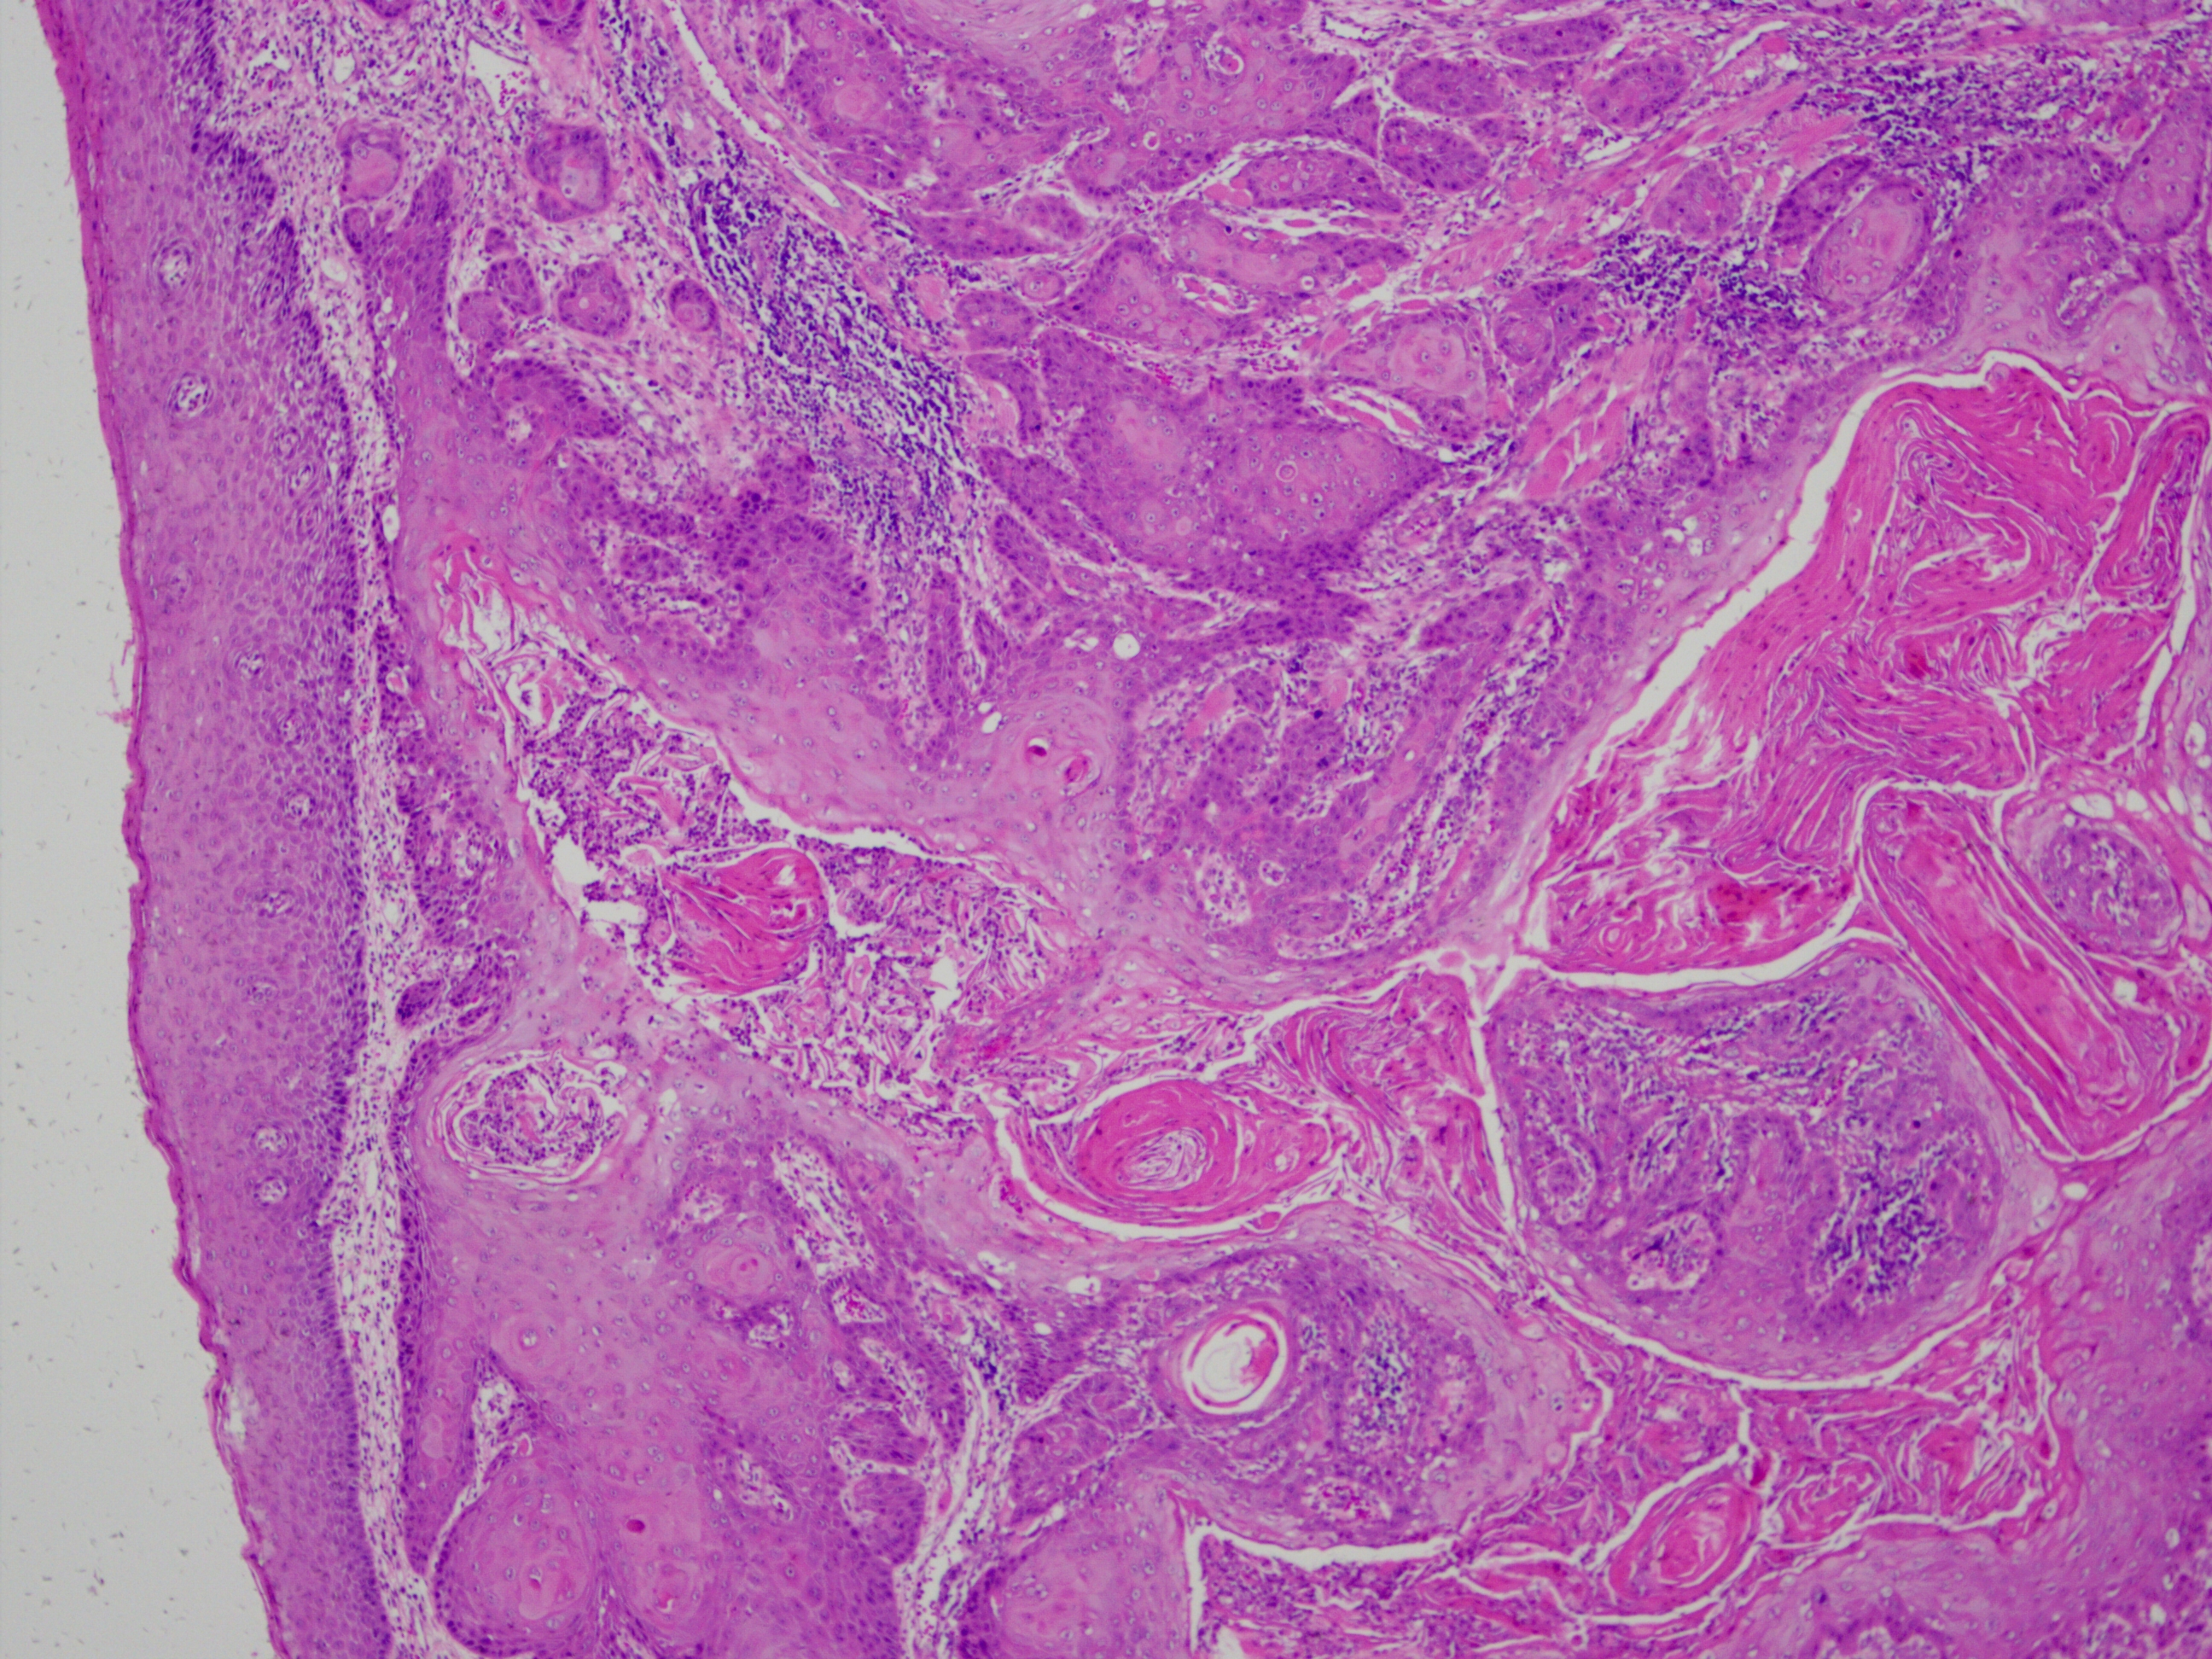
Figure 1. H&E, original magnification ×40.
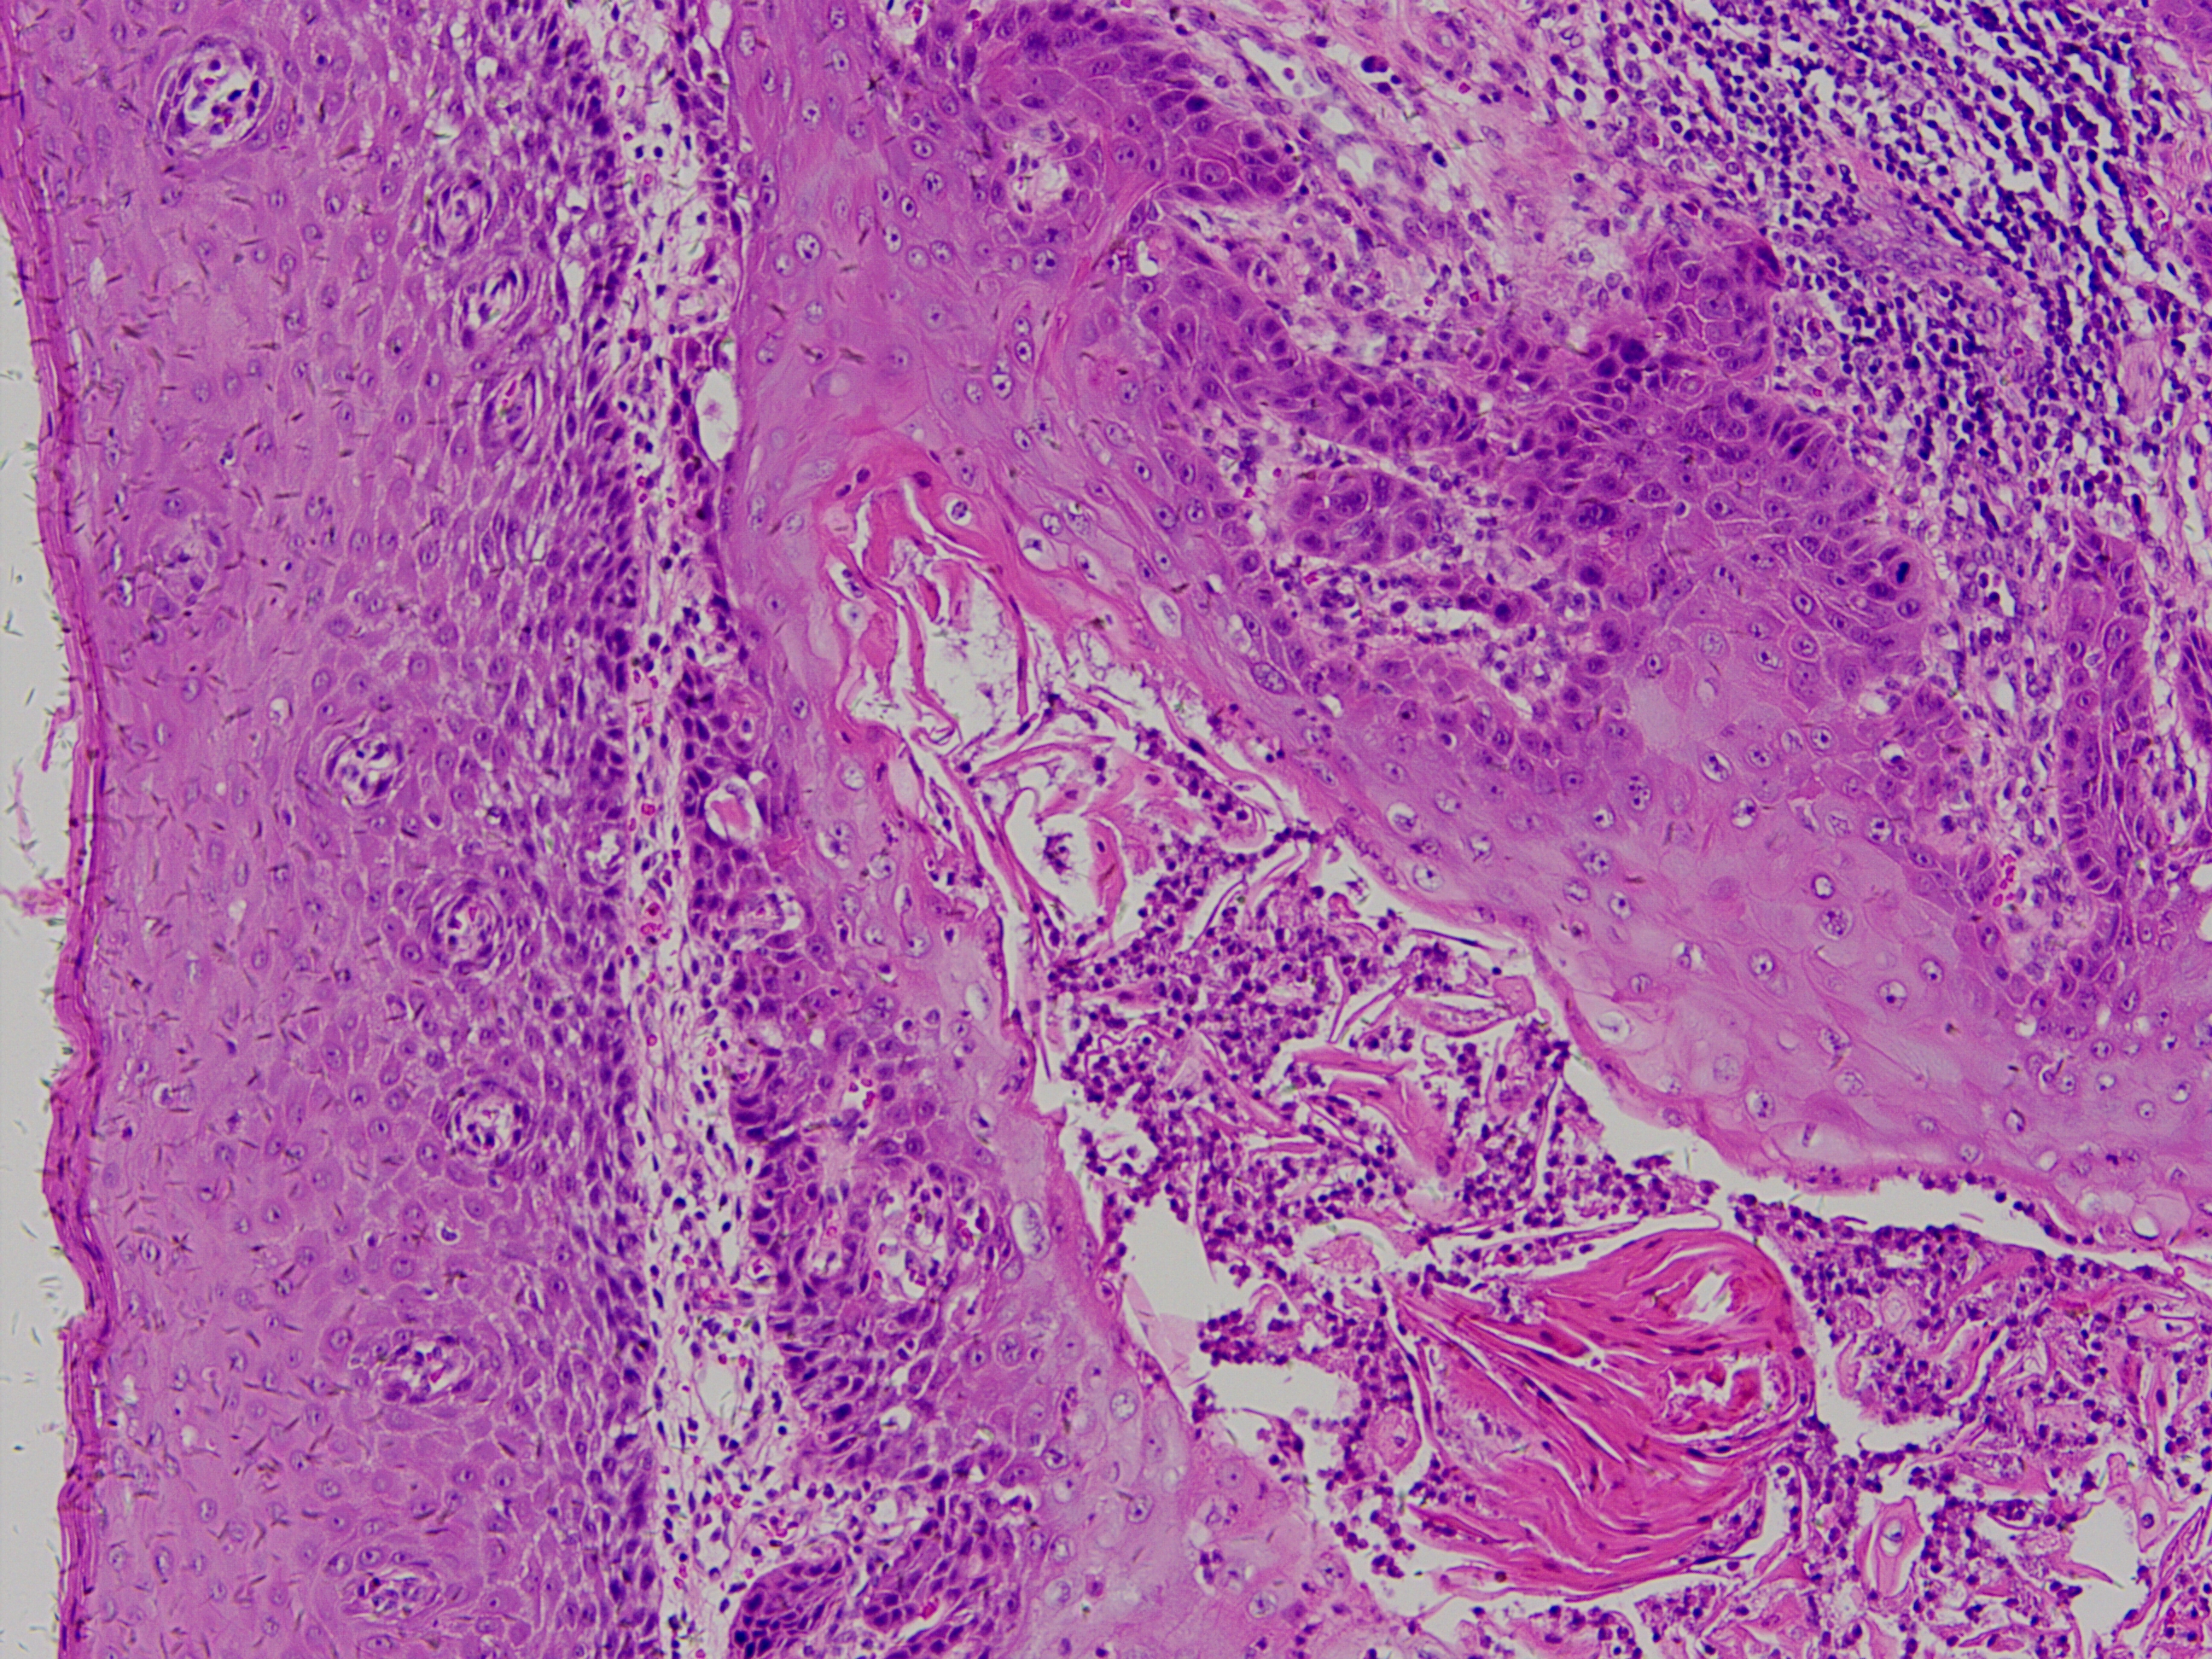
Figure 2. H&E, original magnification ×100.
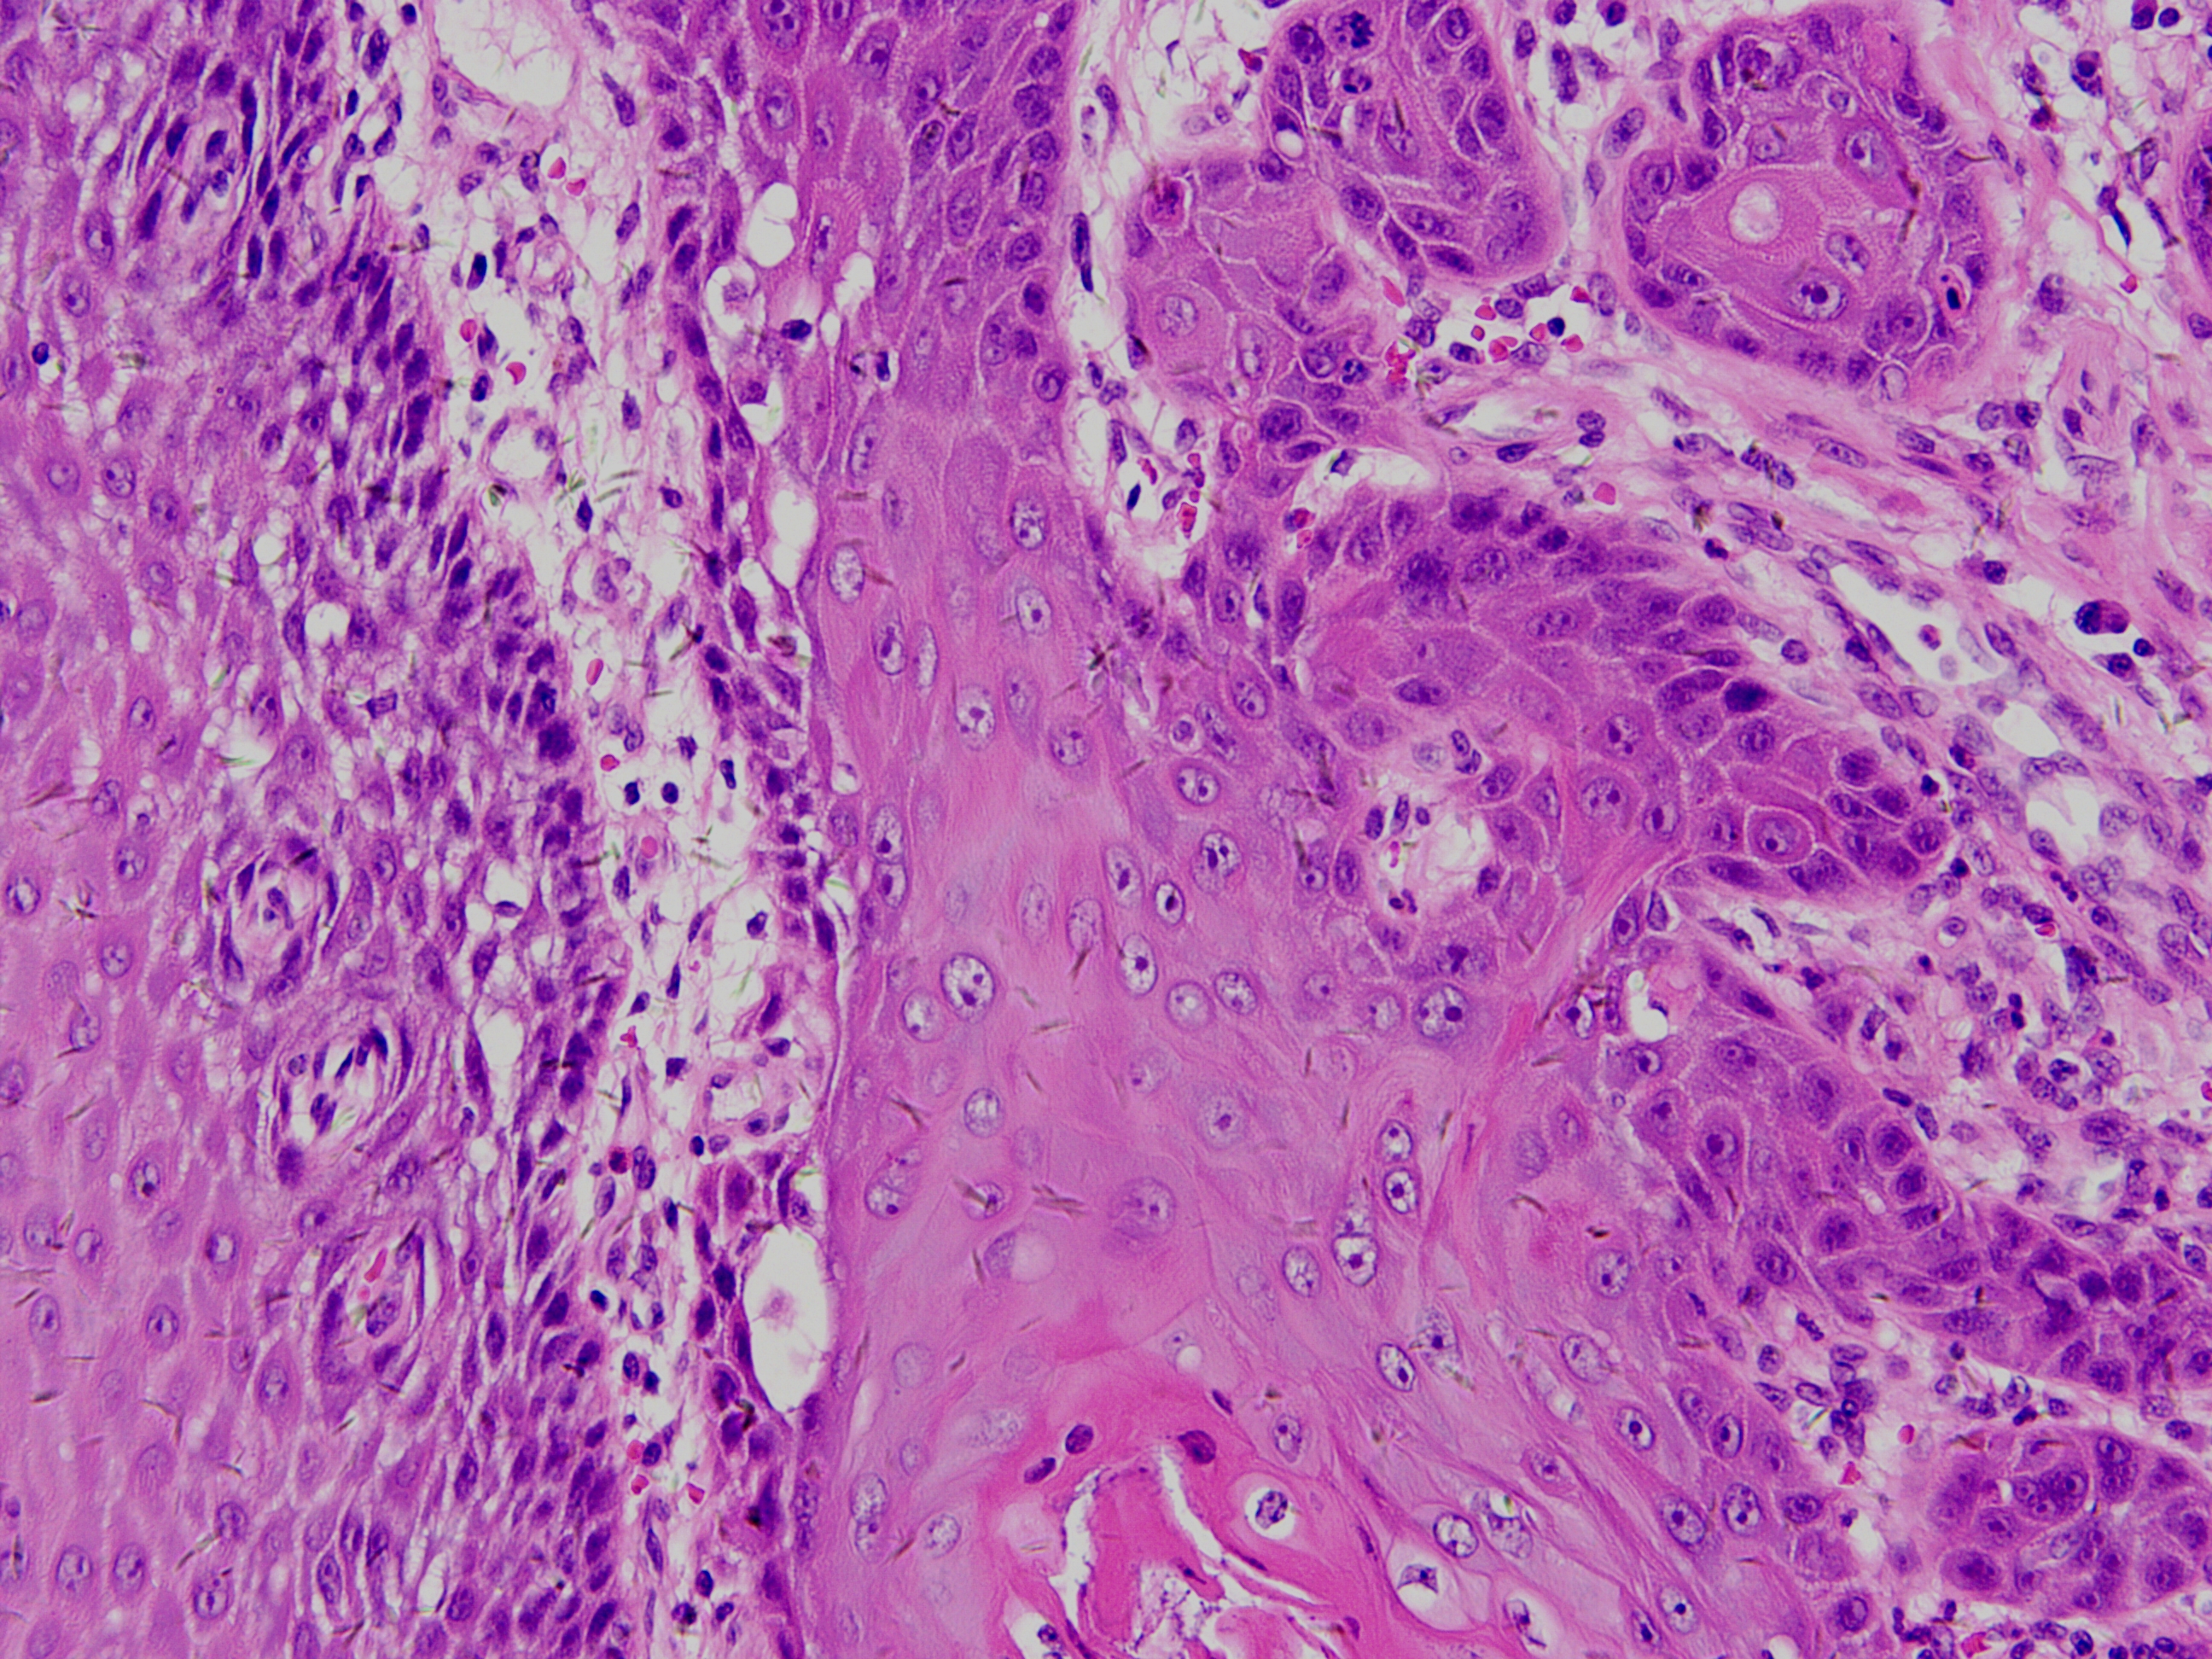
Figure 3. H&E, original magnification ×200.
H&E-stained tissue from a patient who had surgery for a lesion of the tongue. The photos show the lesion.
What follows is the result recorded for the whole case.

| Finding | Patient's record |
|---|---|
| Diagnosis | oral squamous cell carcinoma |
| Differentiation | well differentiated |